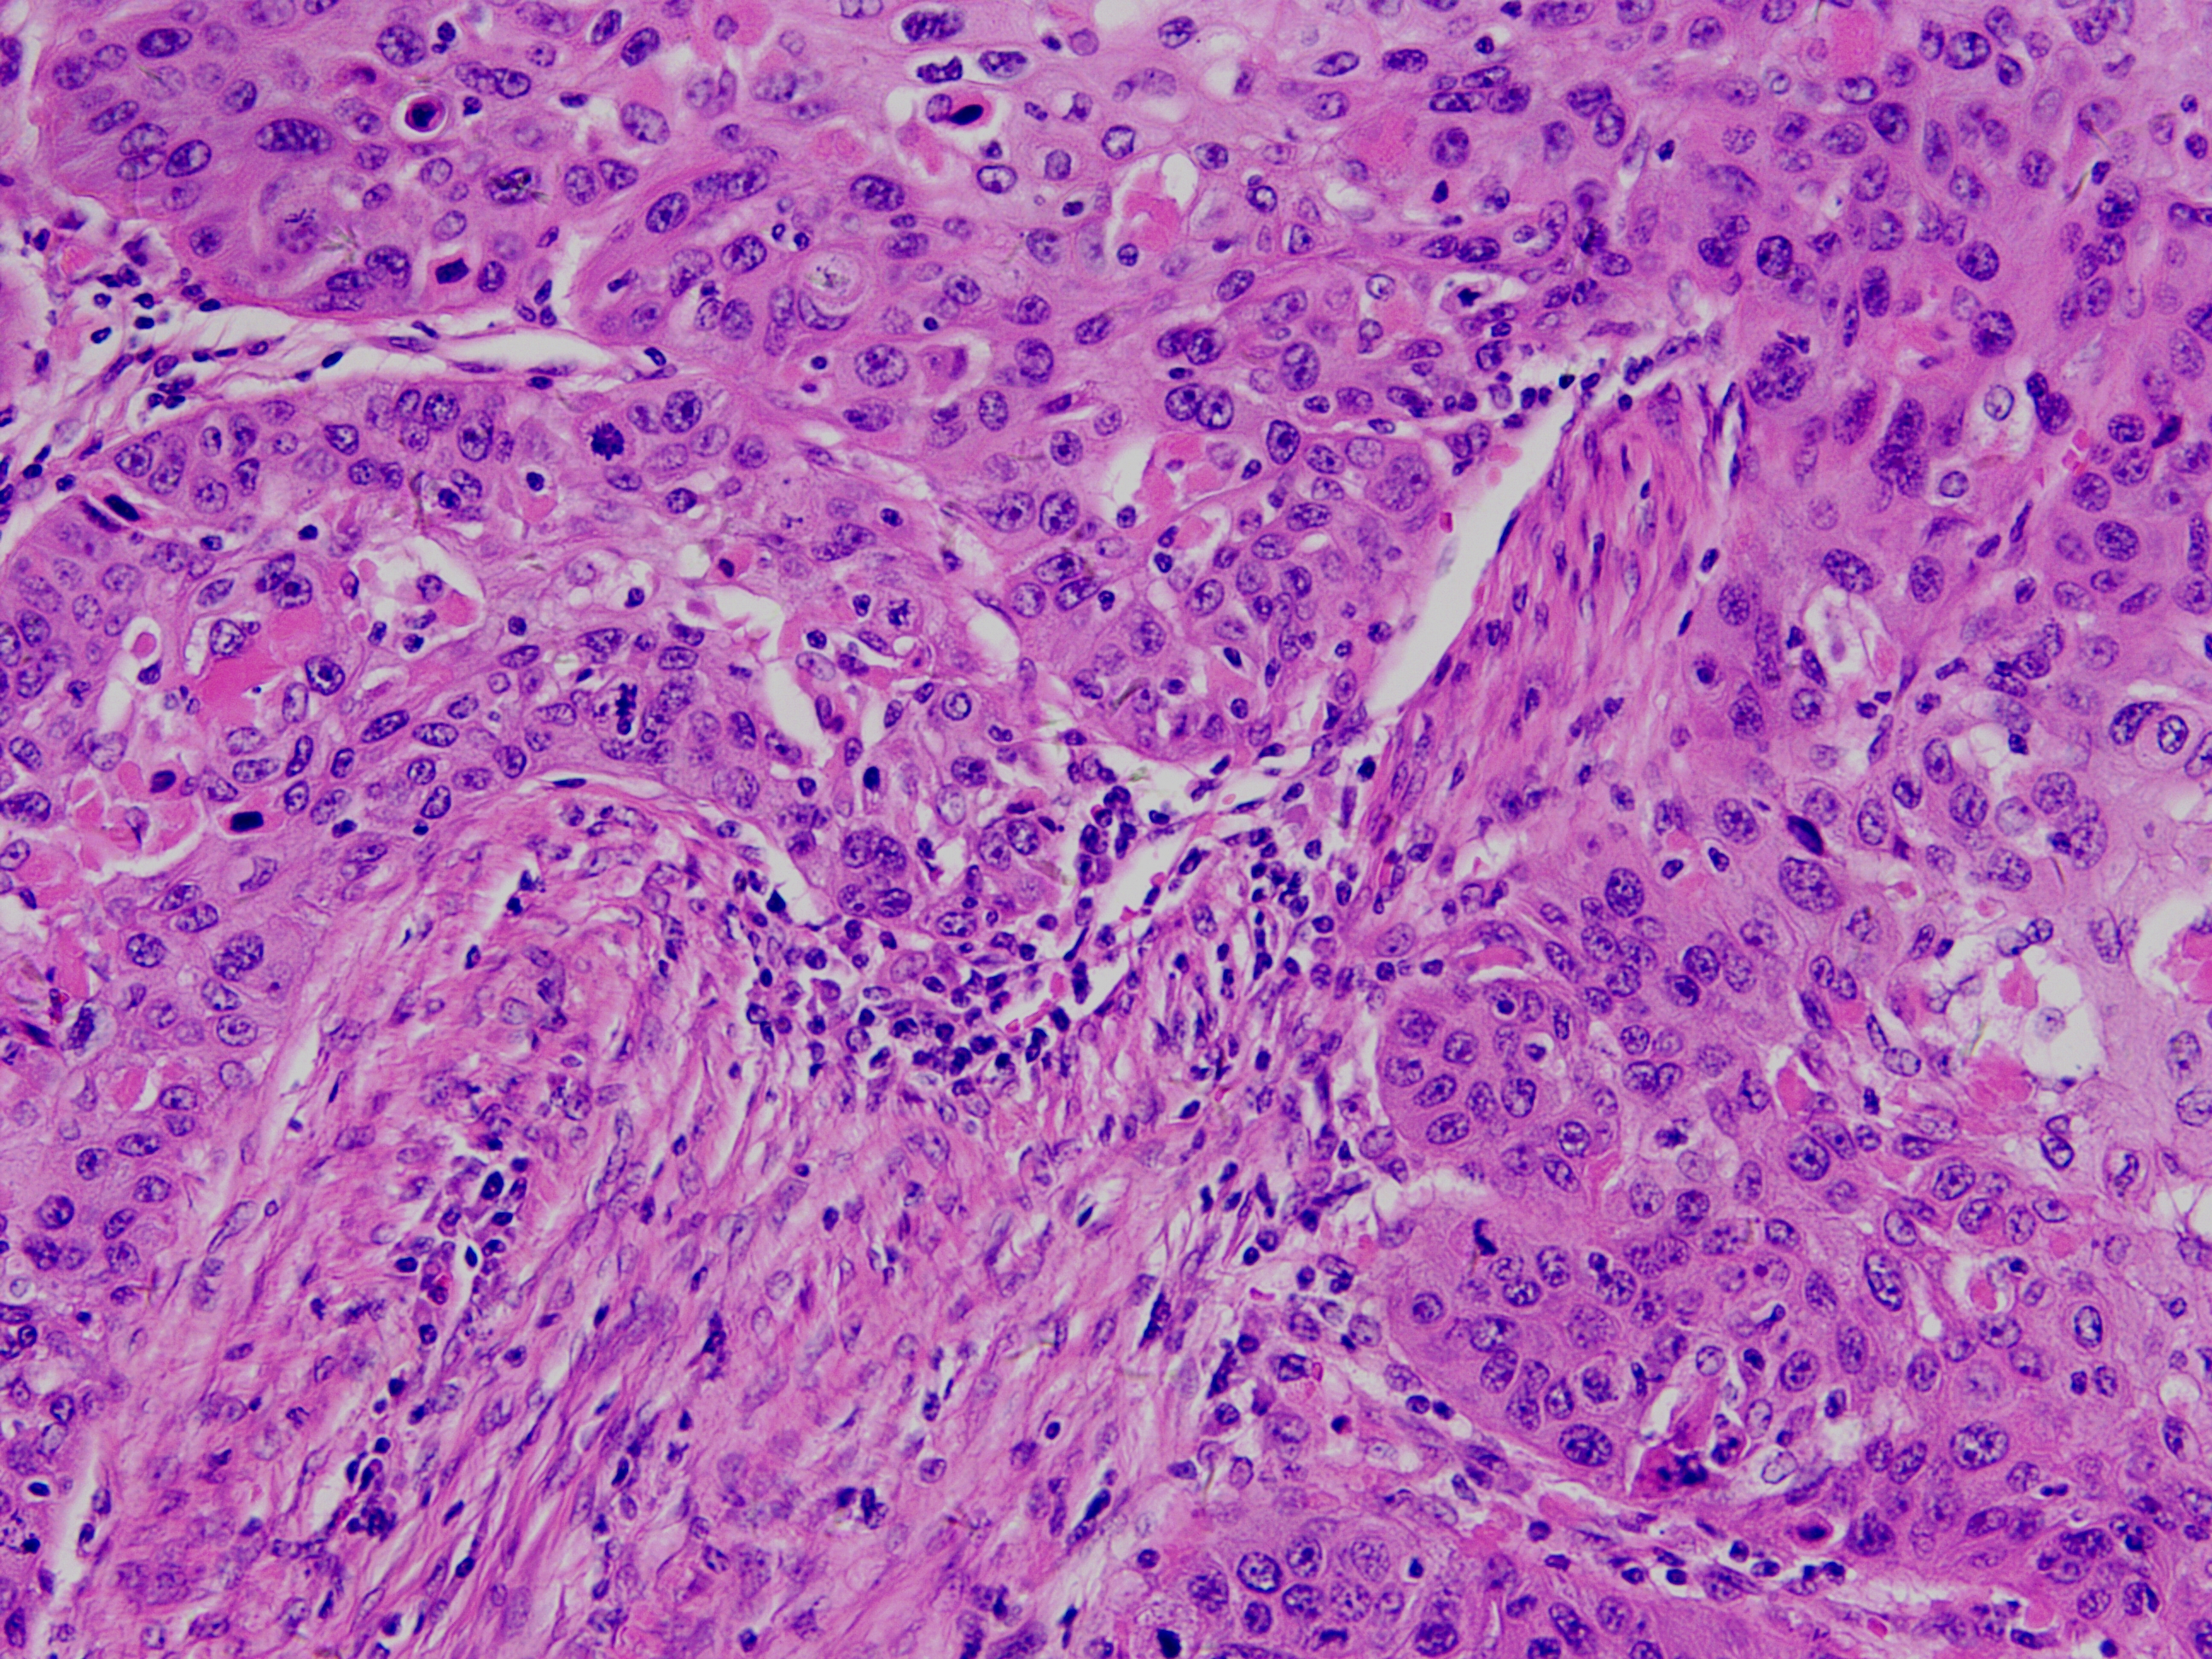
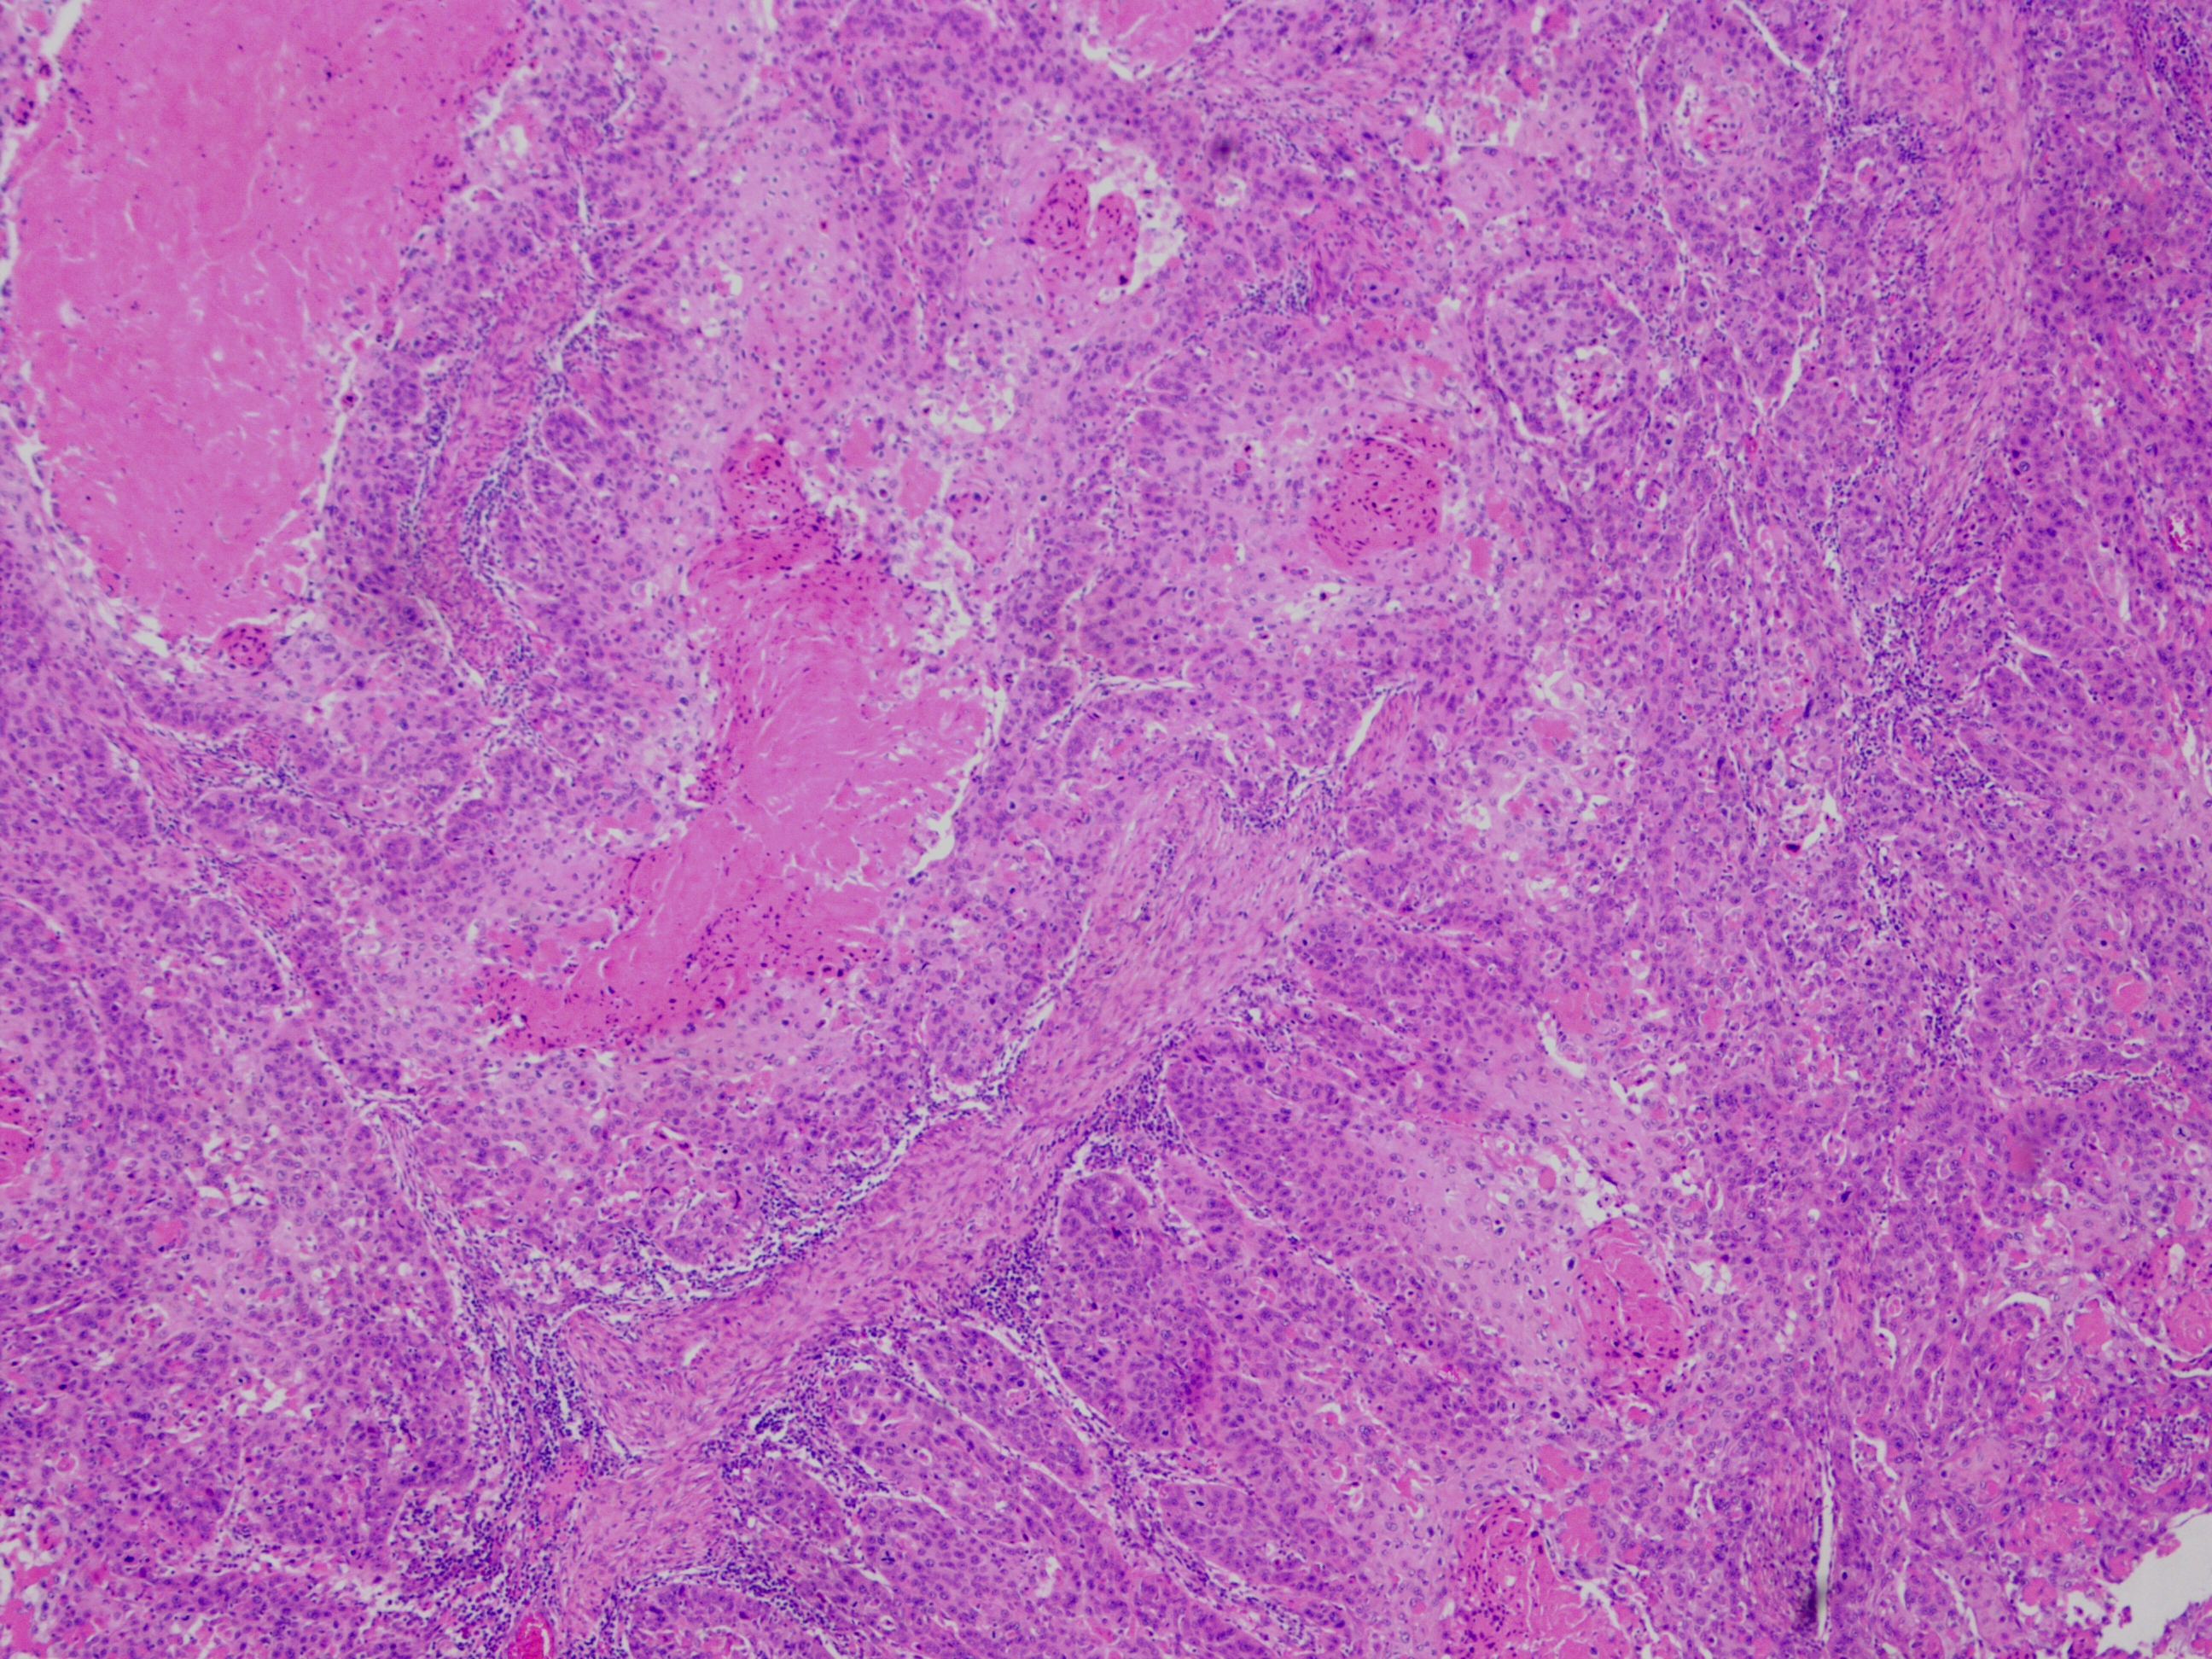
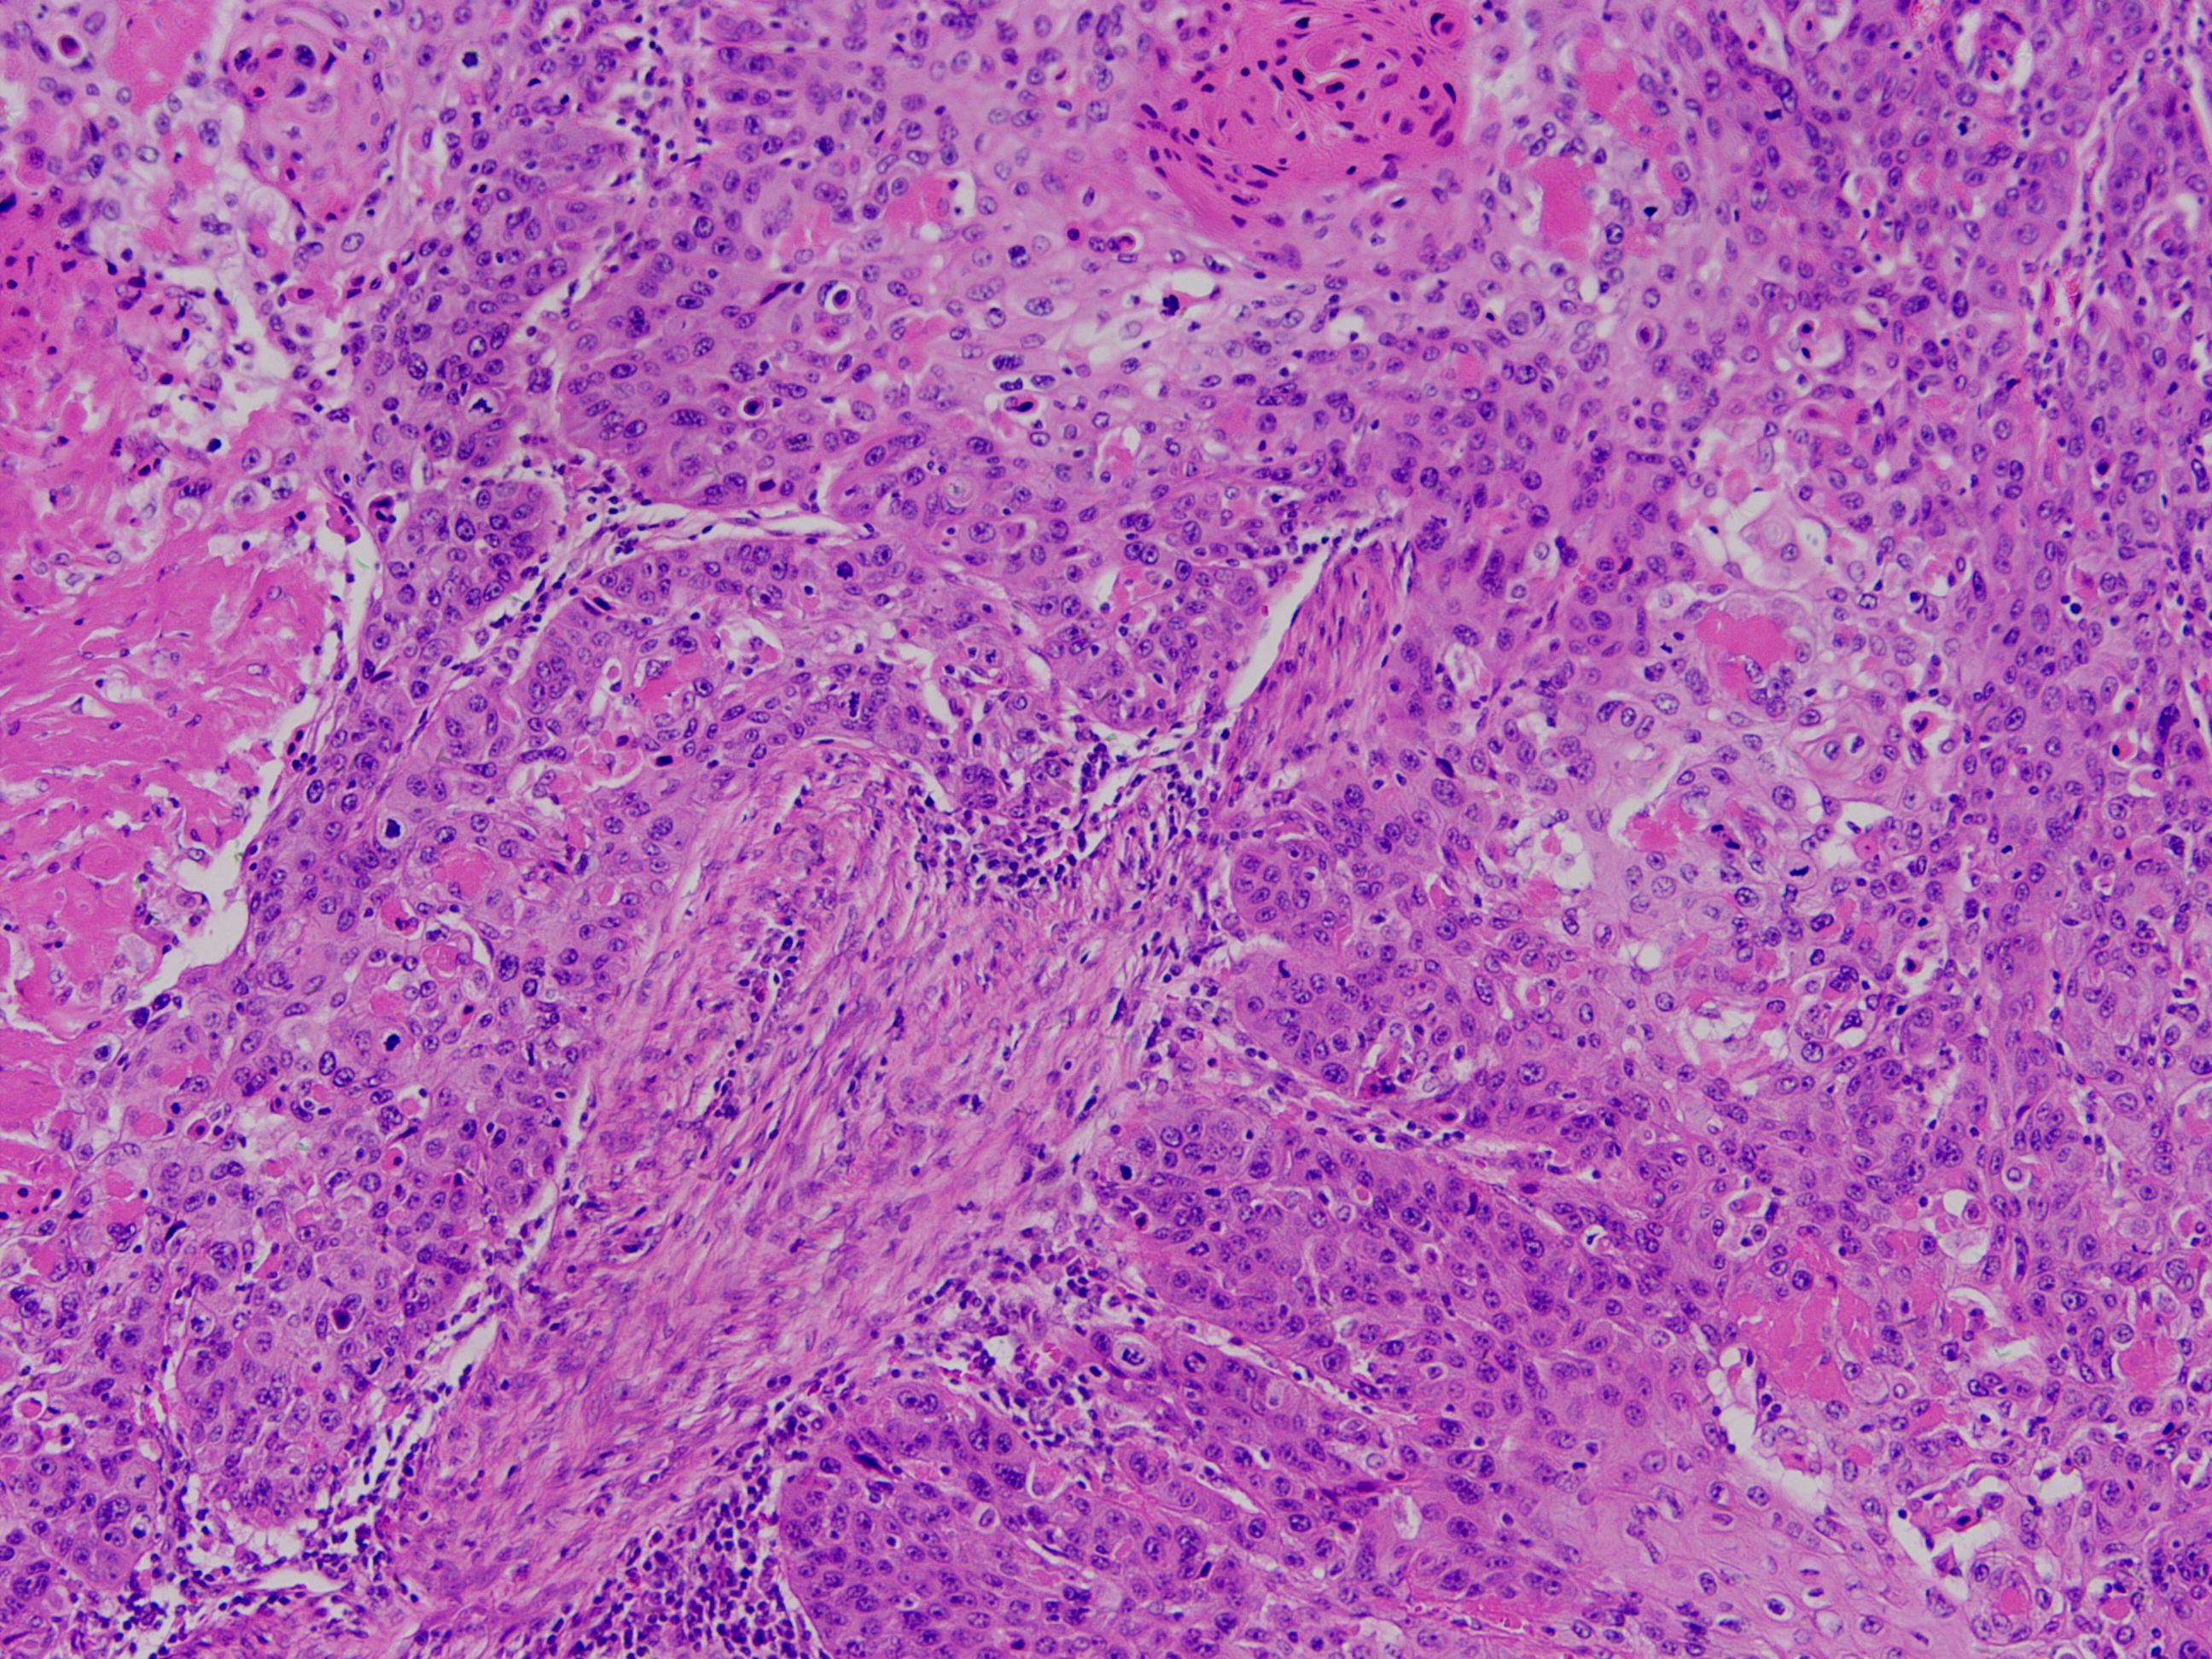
Formalin-fixed, paraffin-embedded tissue from the gingiva or jaw, stained with H&E; three microscope photos from the center of the lesion at original magnifications of x200, x40 and x100, in that order.
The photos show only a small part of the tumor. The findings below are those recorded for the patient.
Diagnosis: squamous cell carcinoma
Tumor differentiation: moderately differentiated
Perineural invasion: not recorded
Vascular invasion: not recorded
Lymph node metastasis: not recorded
Surgical margin: negative